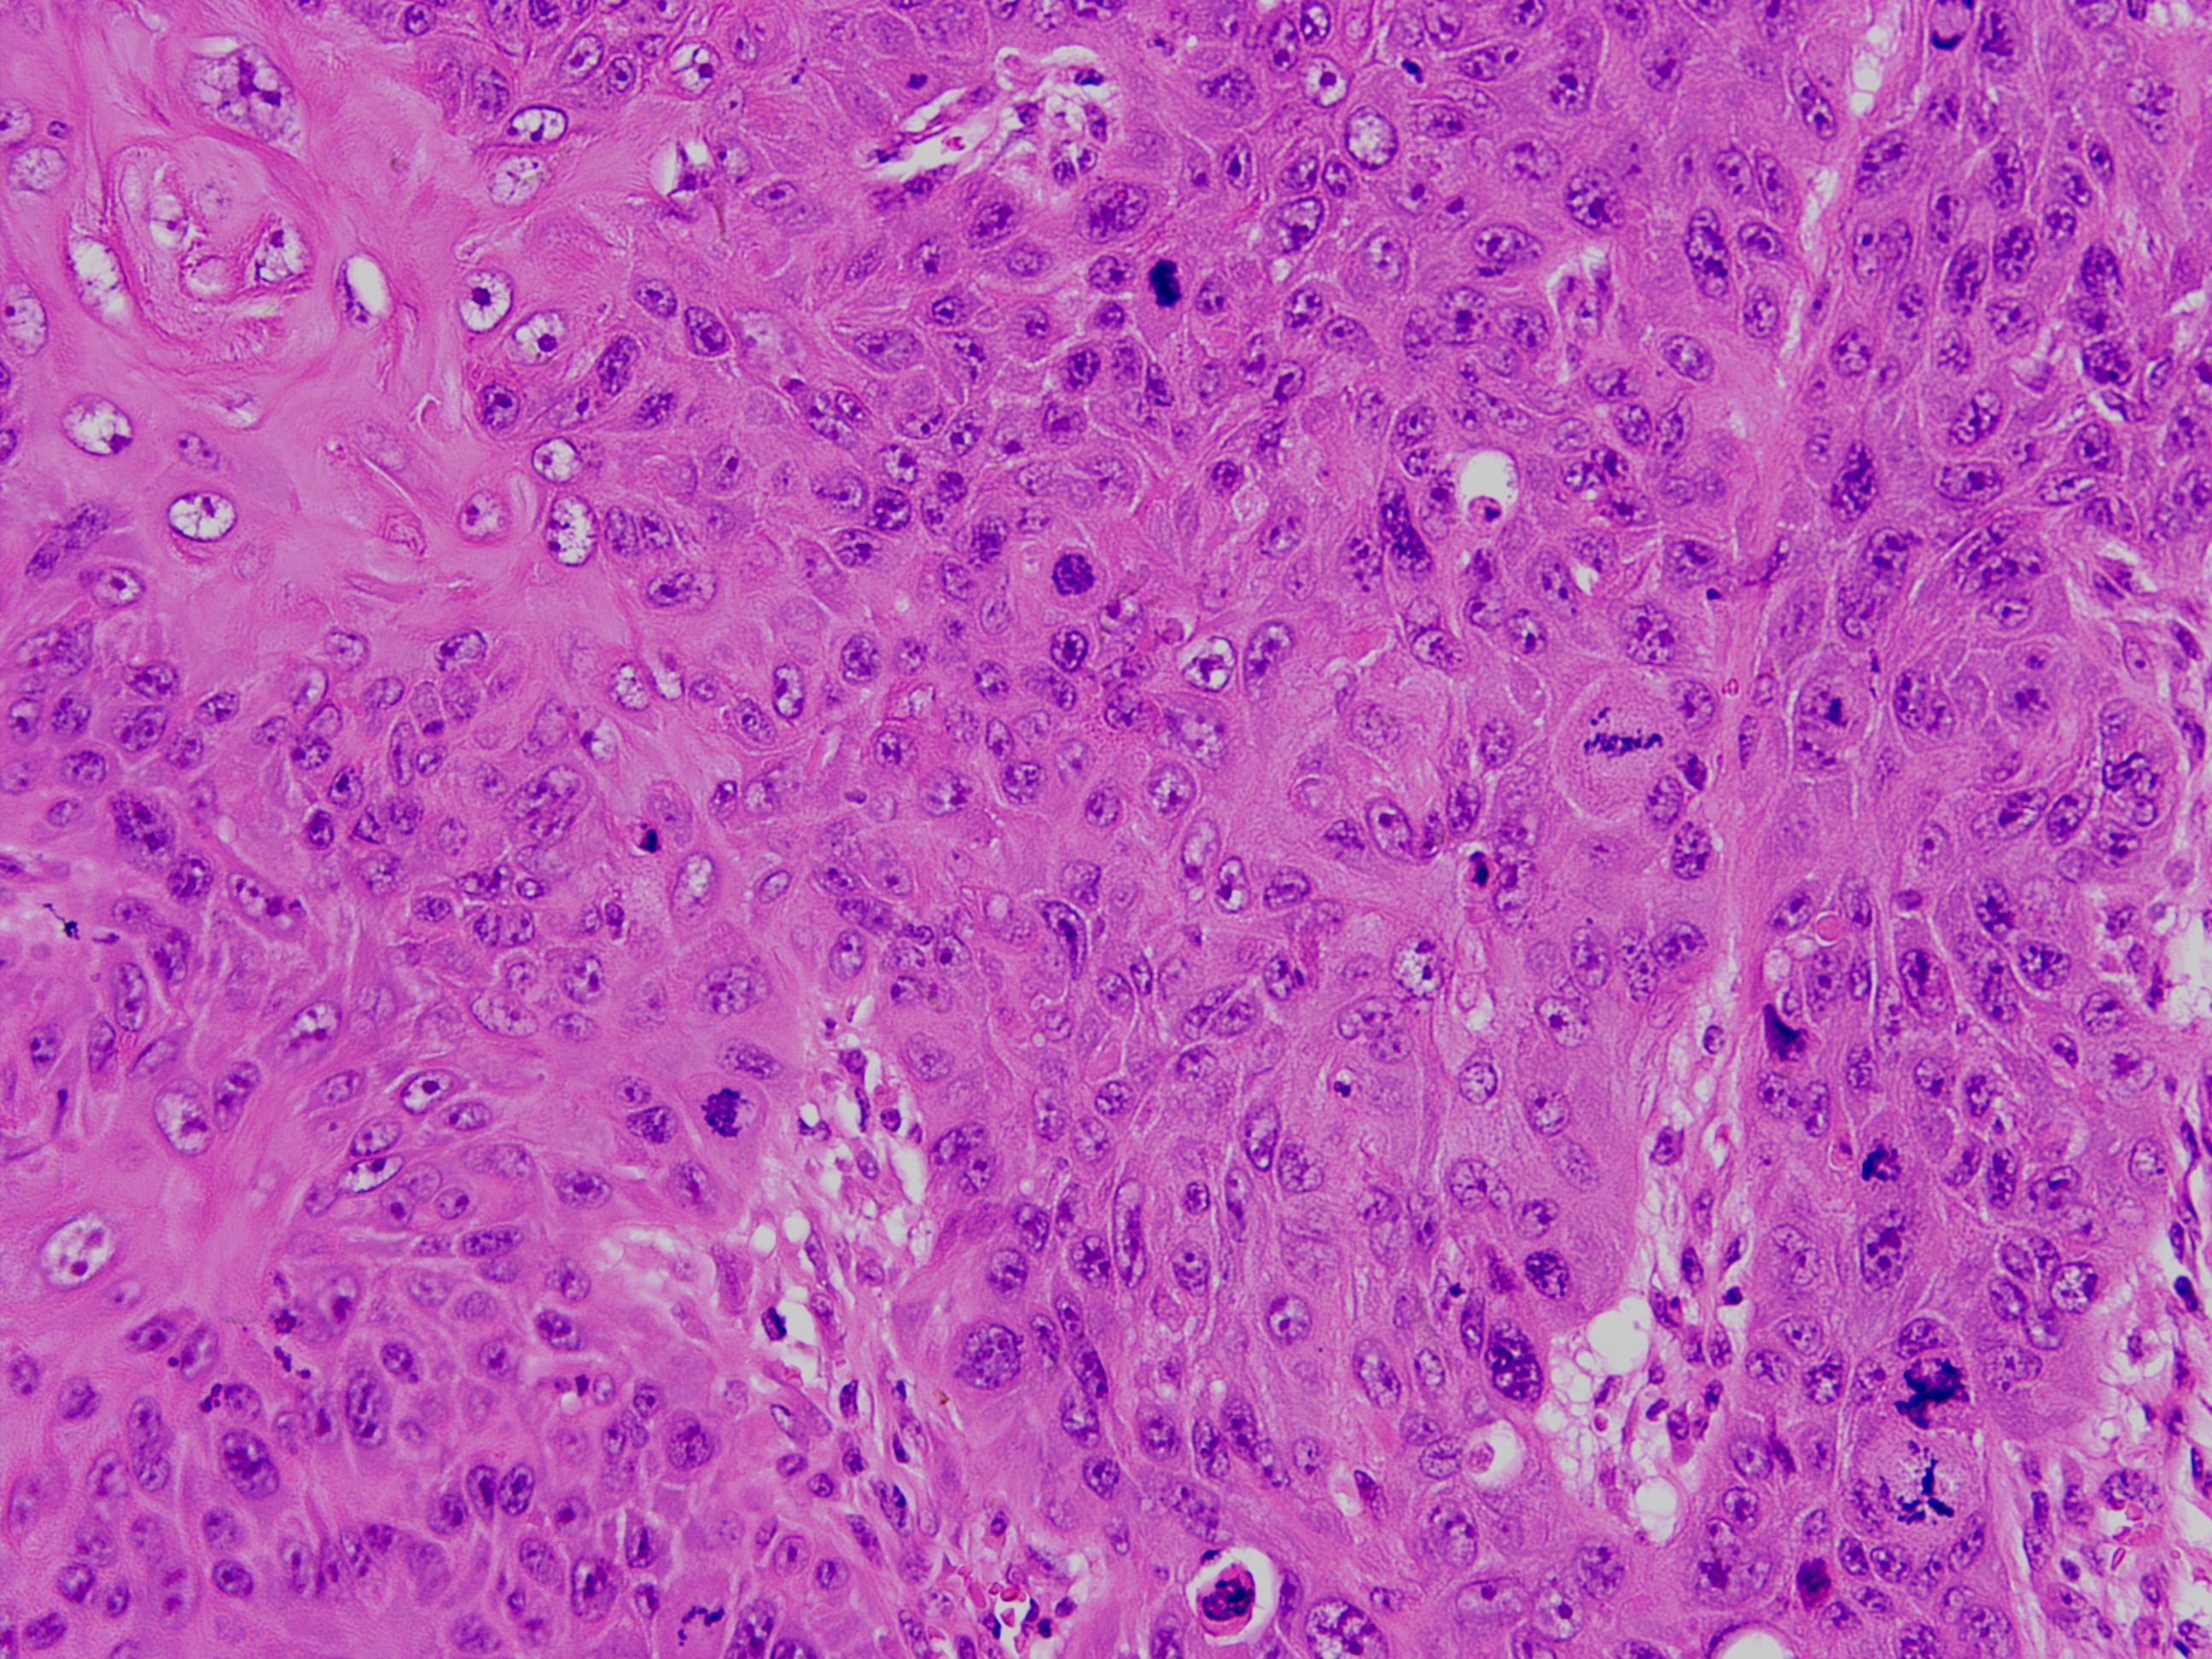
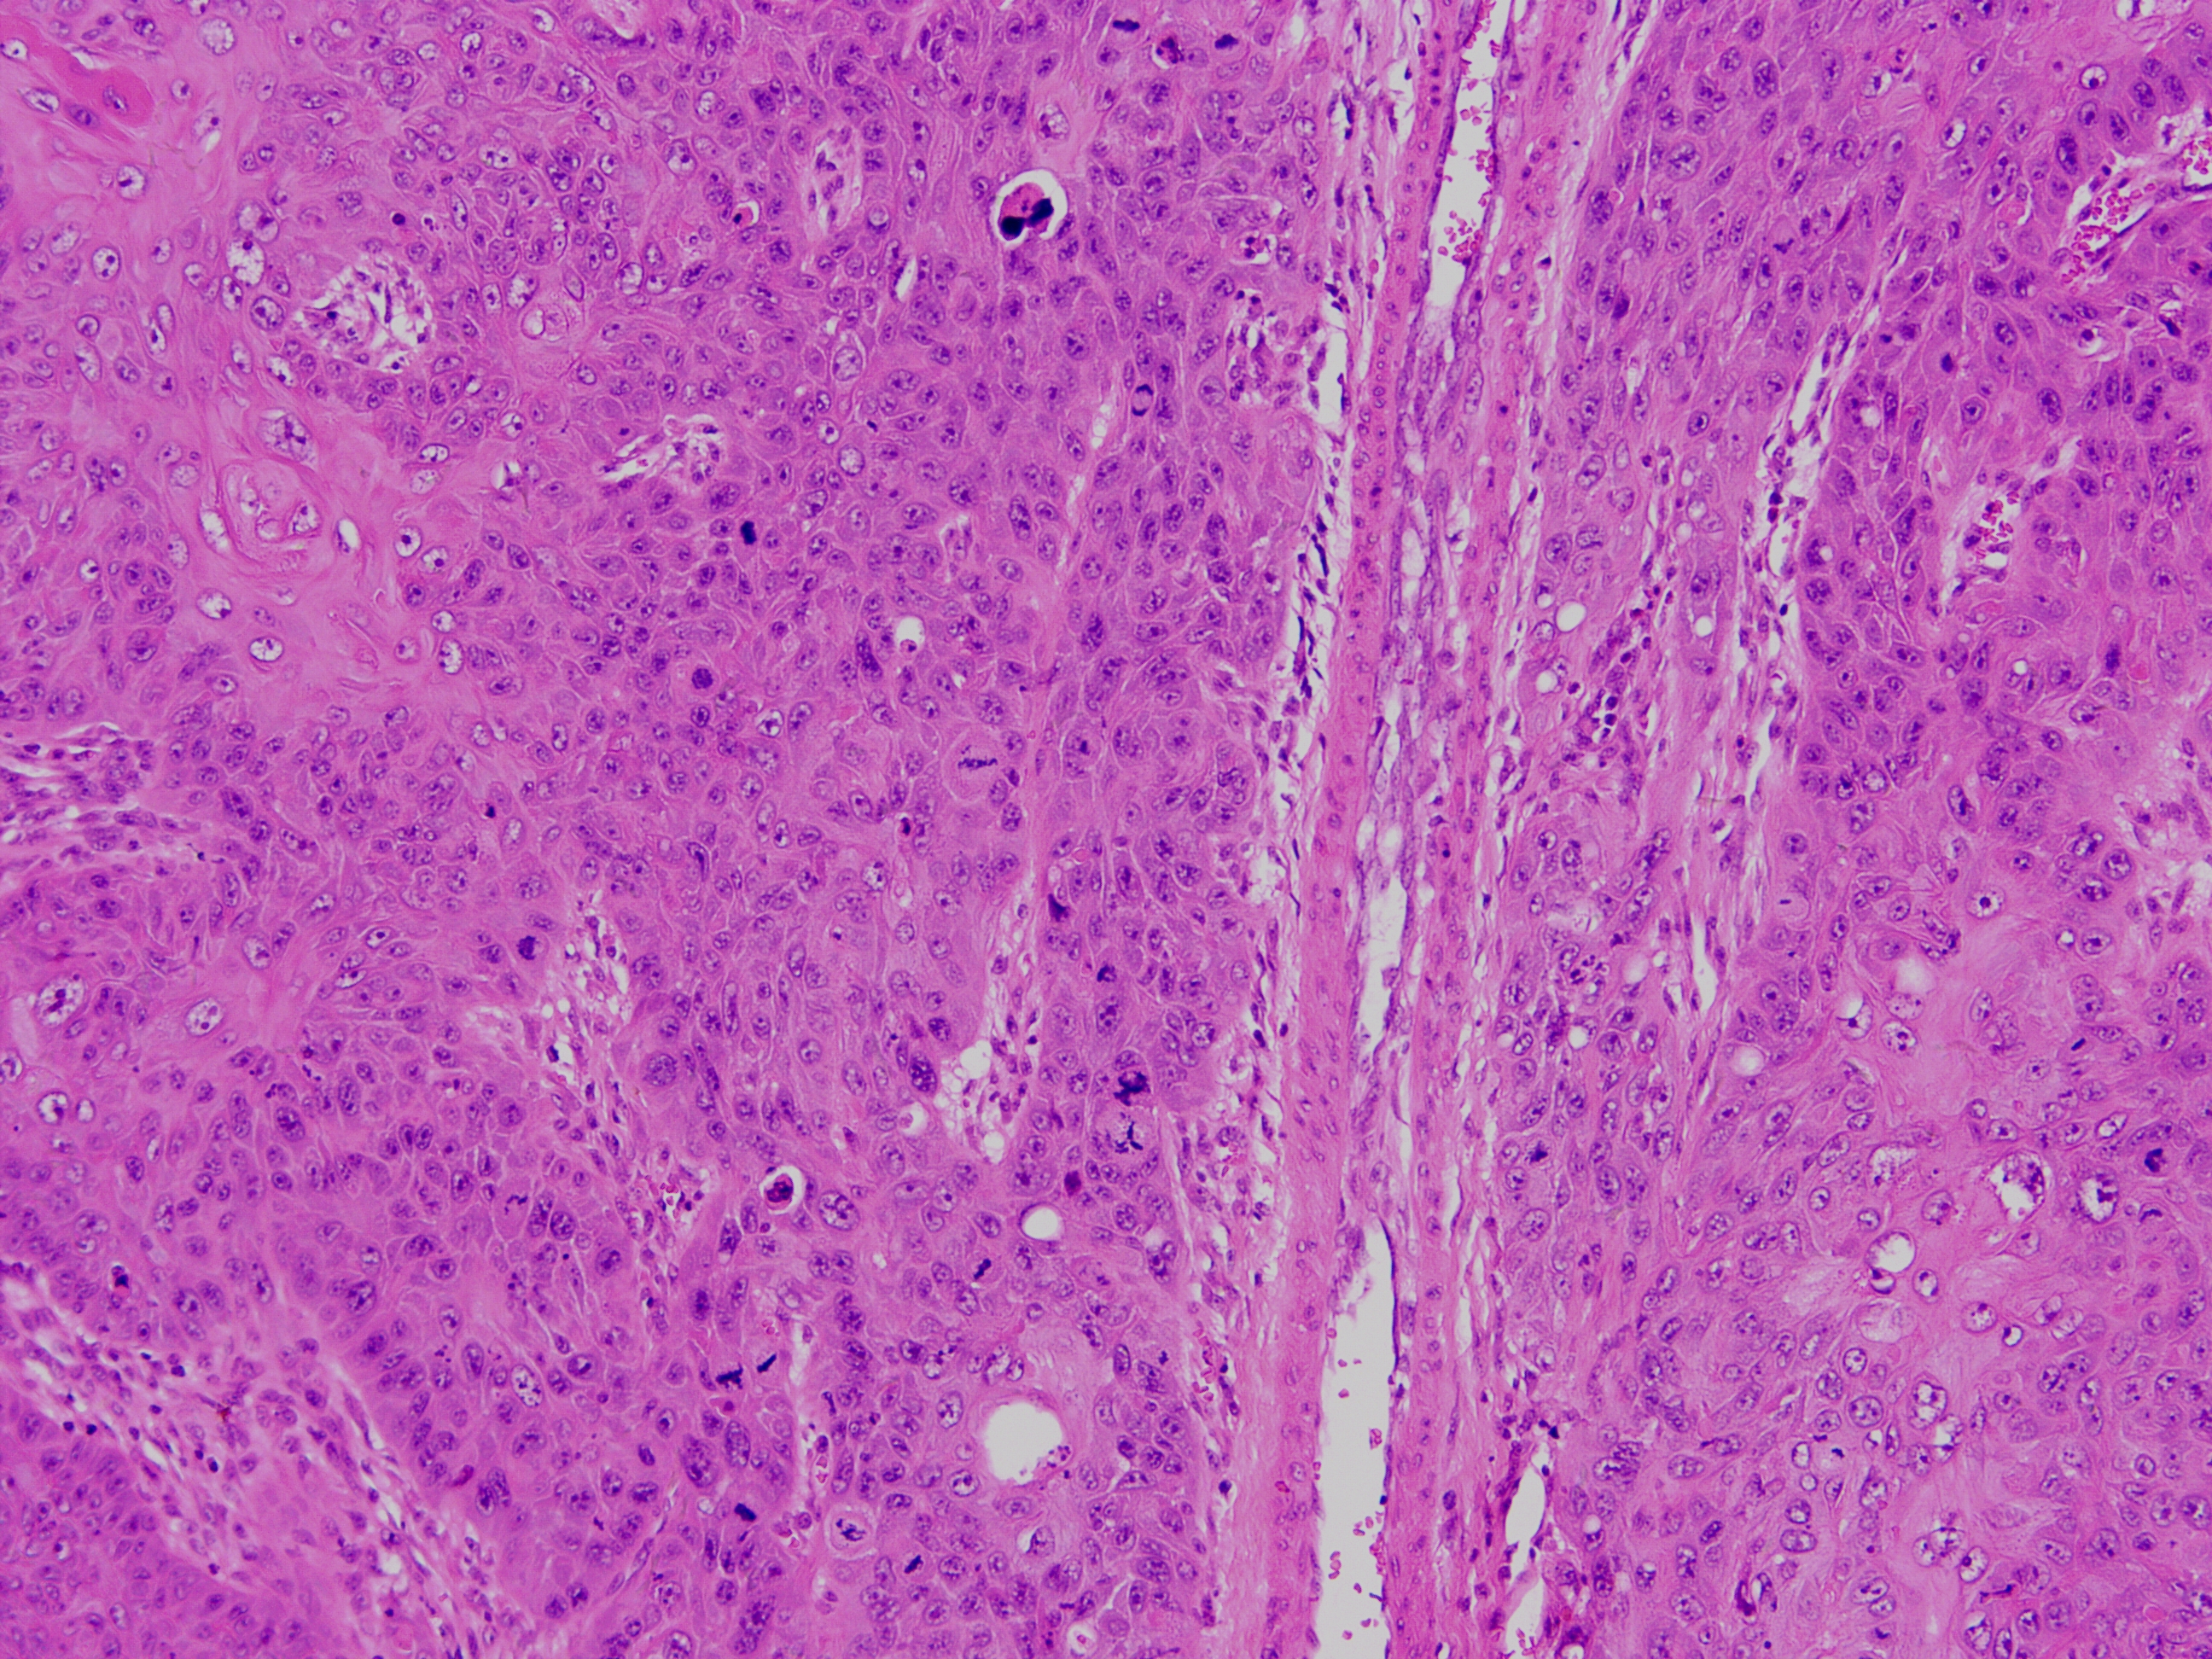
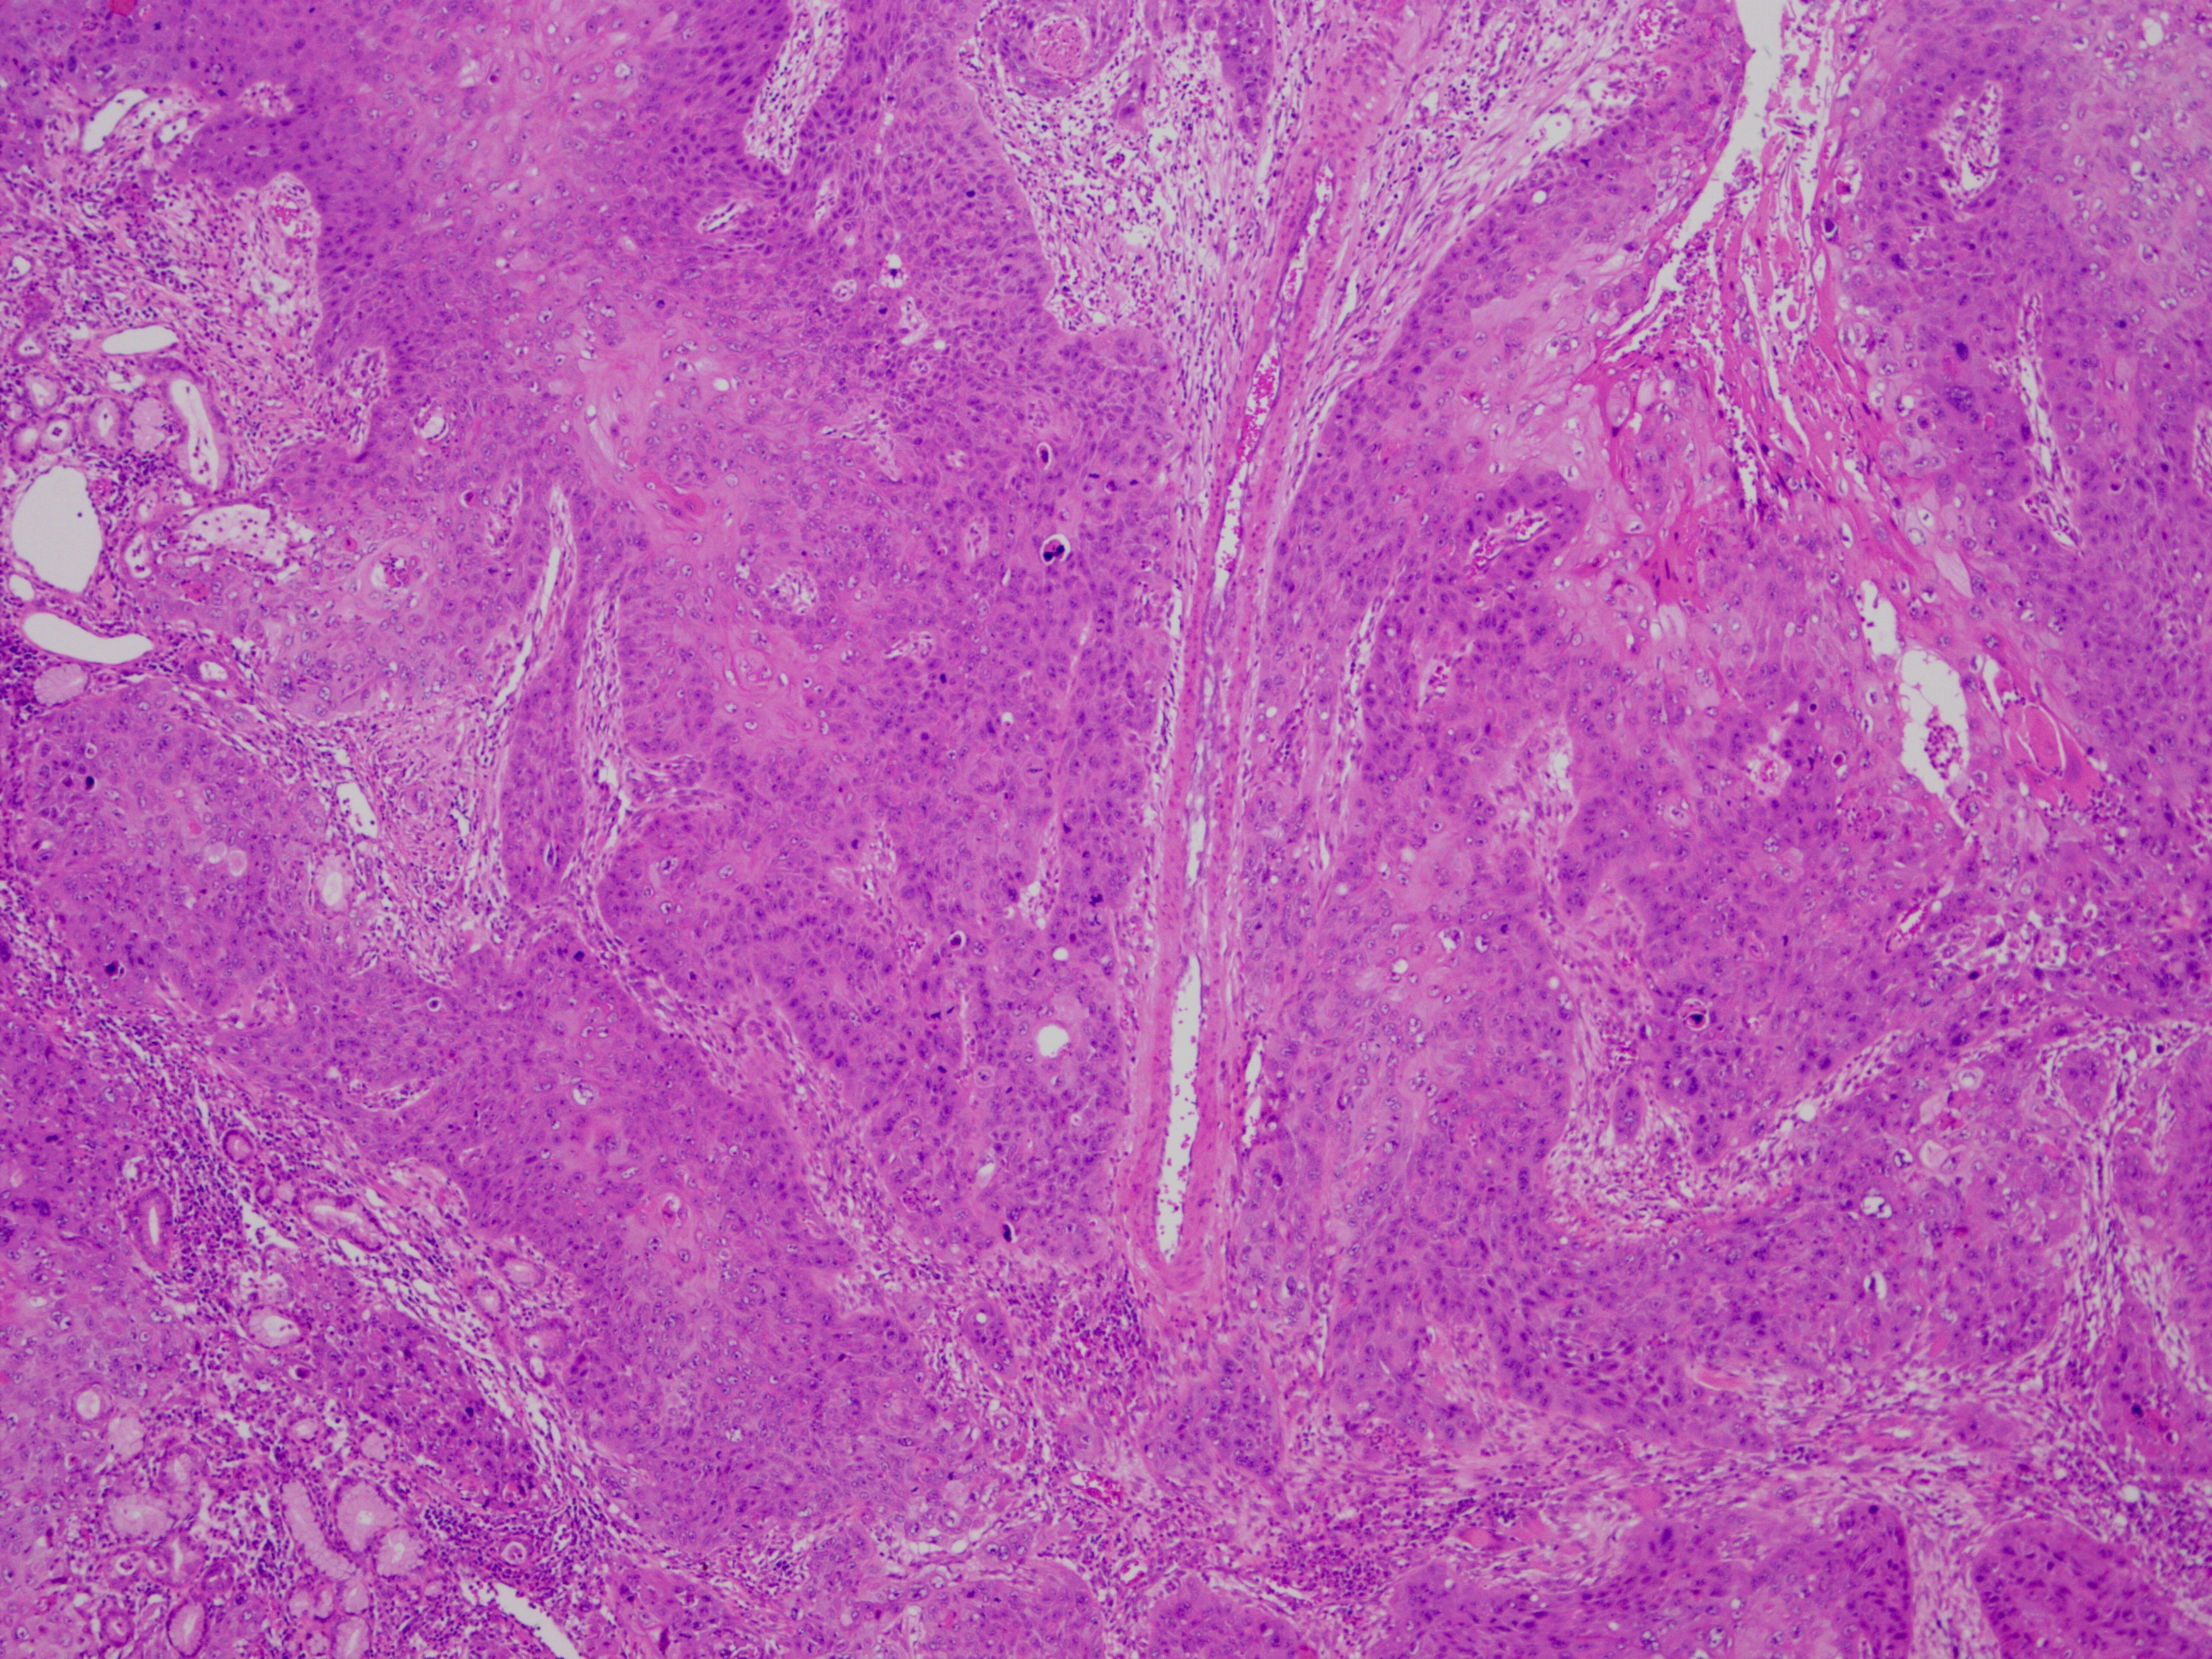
Hematoxylin and eosin section from the tongue, with the center of the lesion photographed through the microscope at ×200, ×100 and ×40, in that order.
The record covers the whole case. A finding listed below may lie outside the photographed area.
The patient's tumor was reported as moderately differentiated squamous cell carcinoma (G2). The record shows no perineural invasion (PNI), intravascular tumor emboli or lymph node metastasis. The resection margin was clear of tumor.